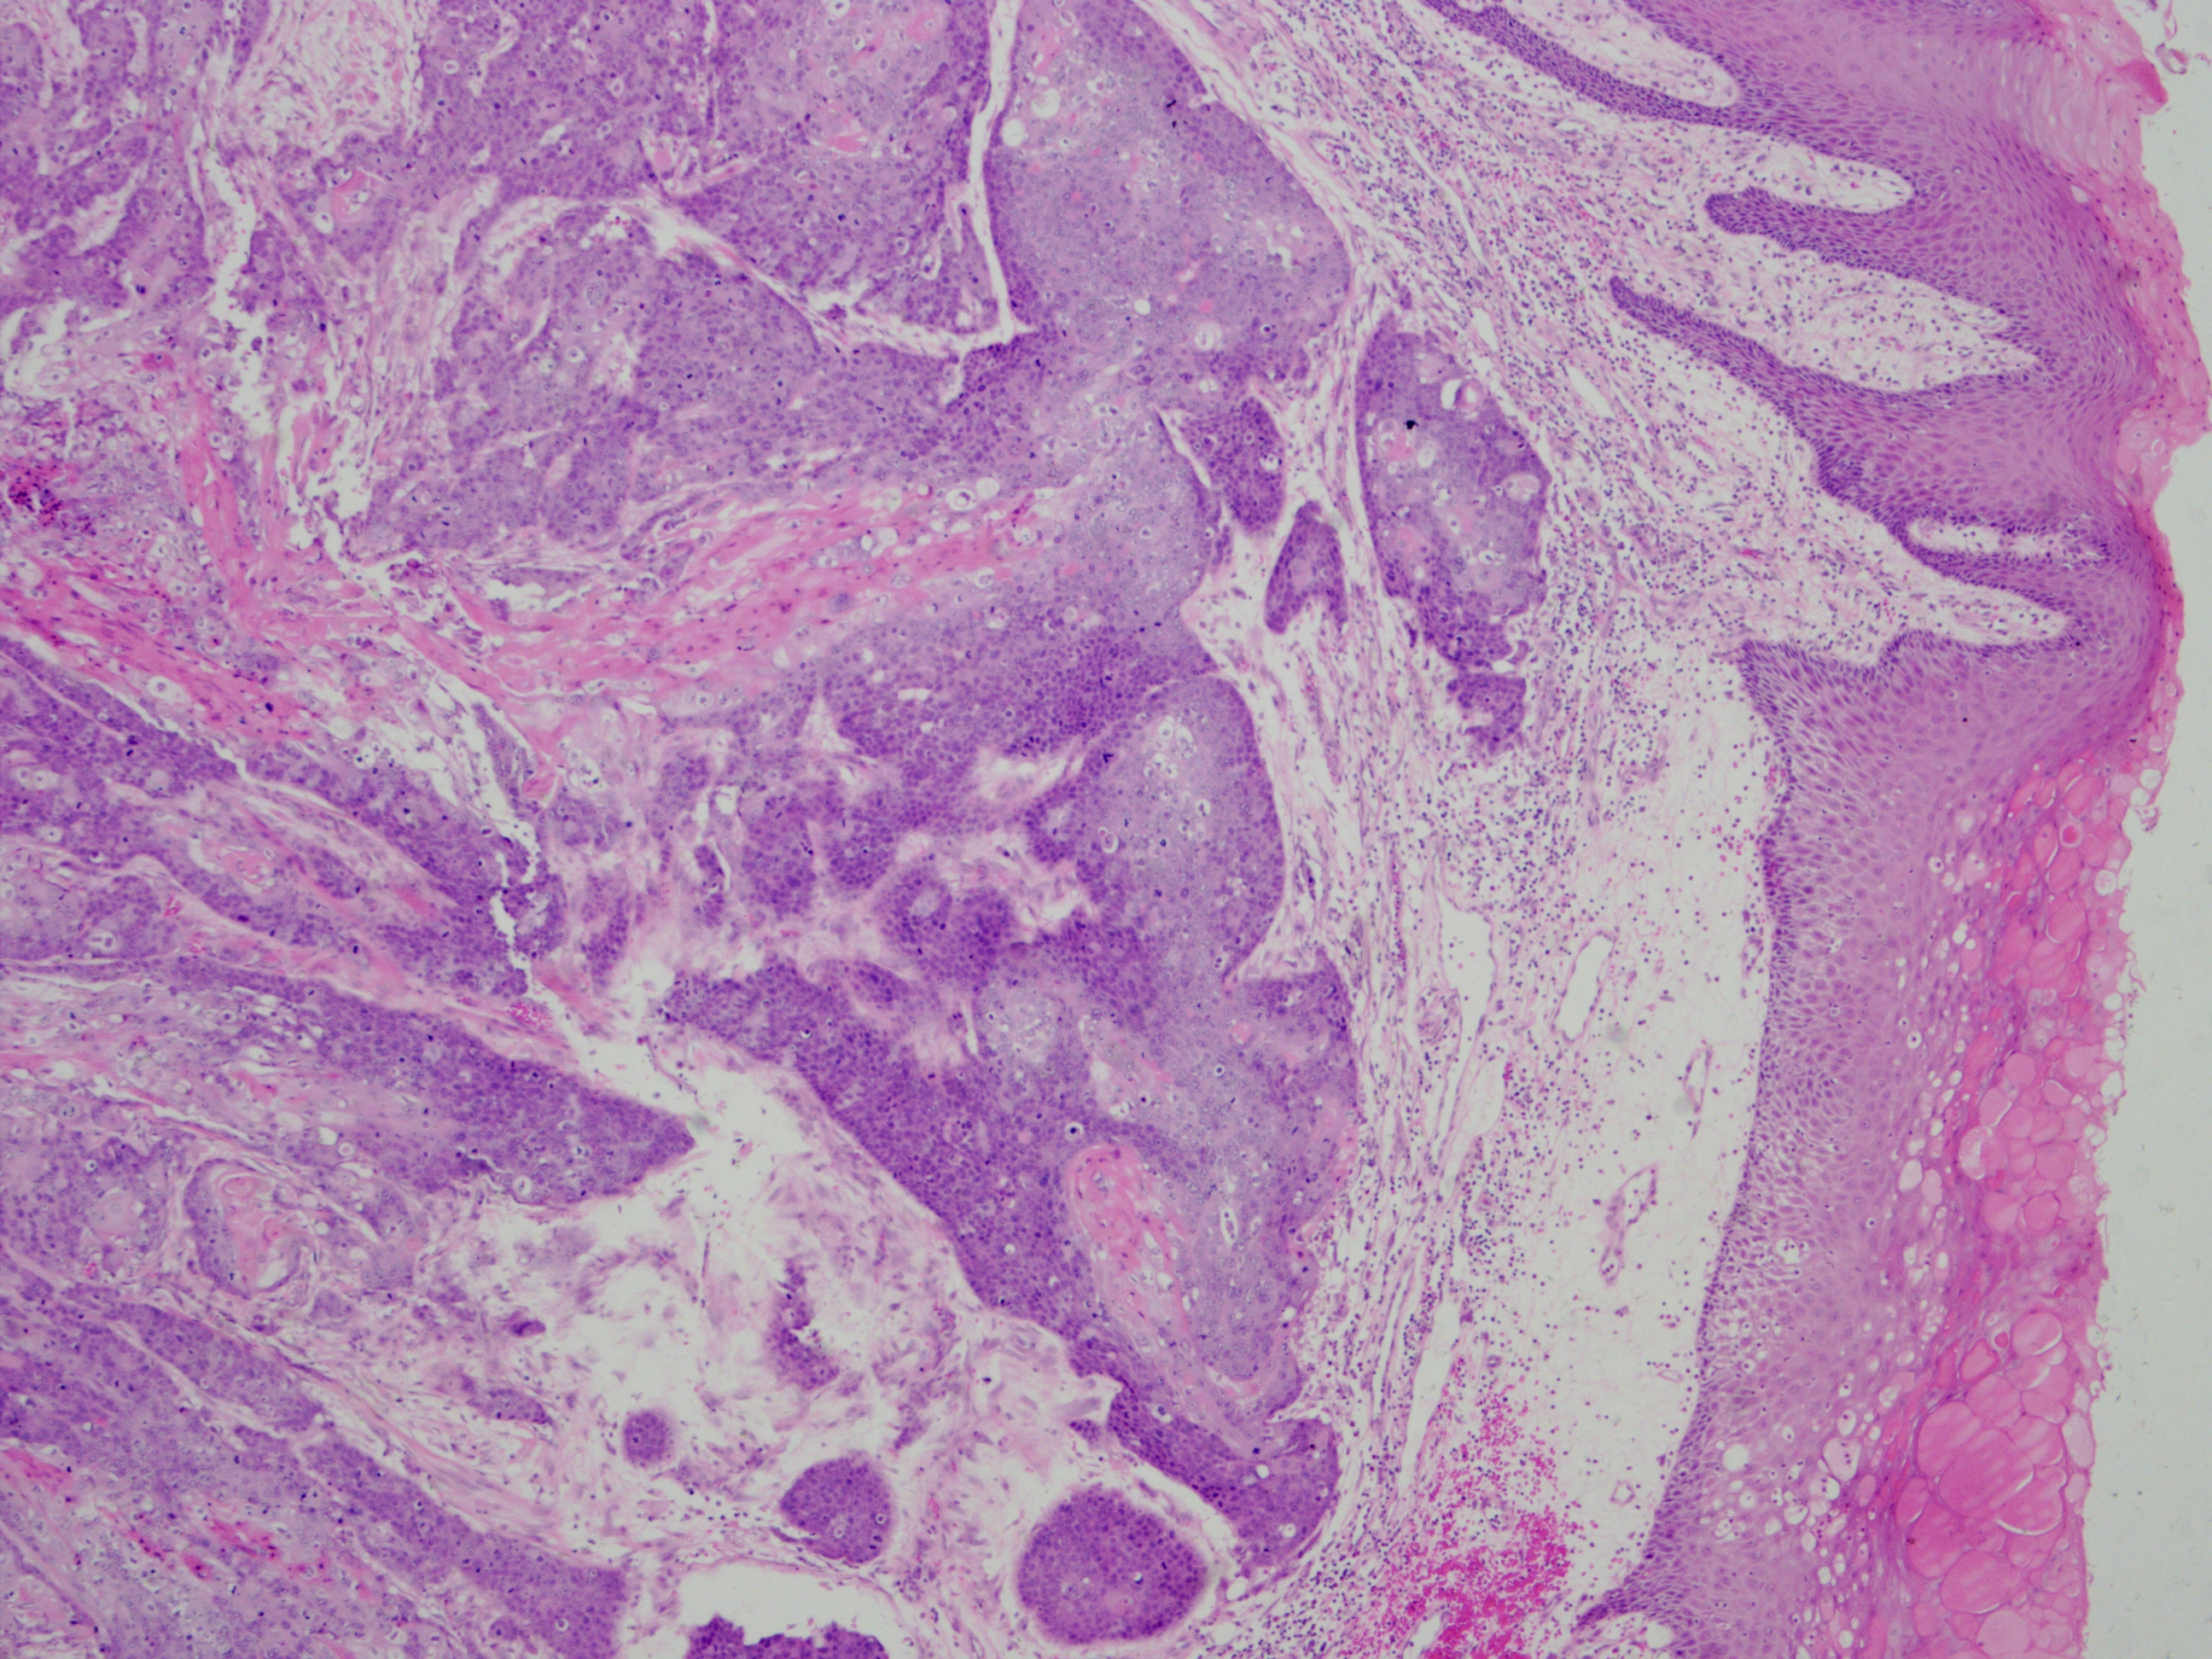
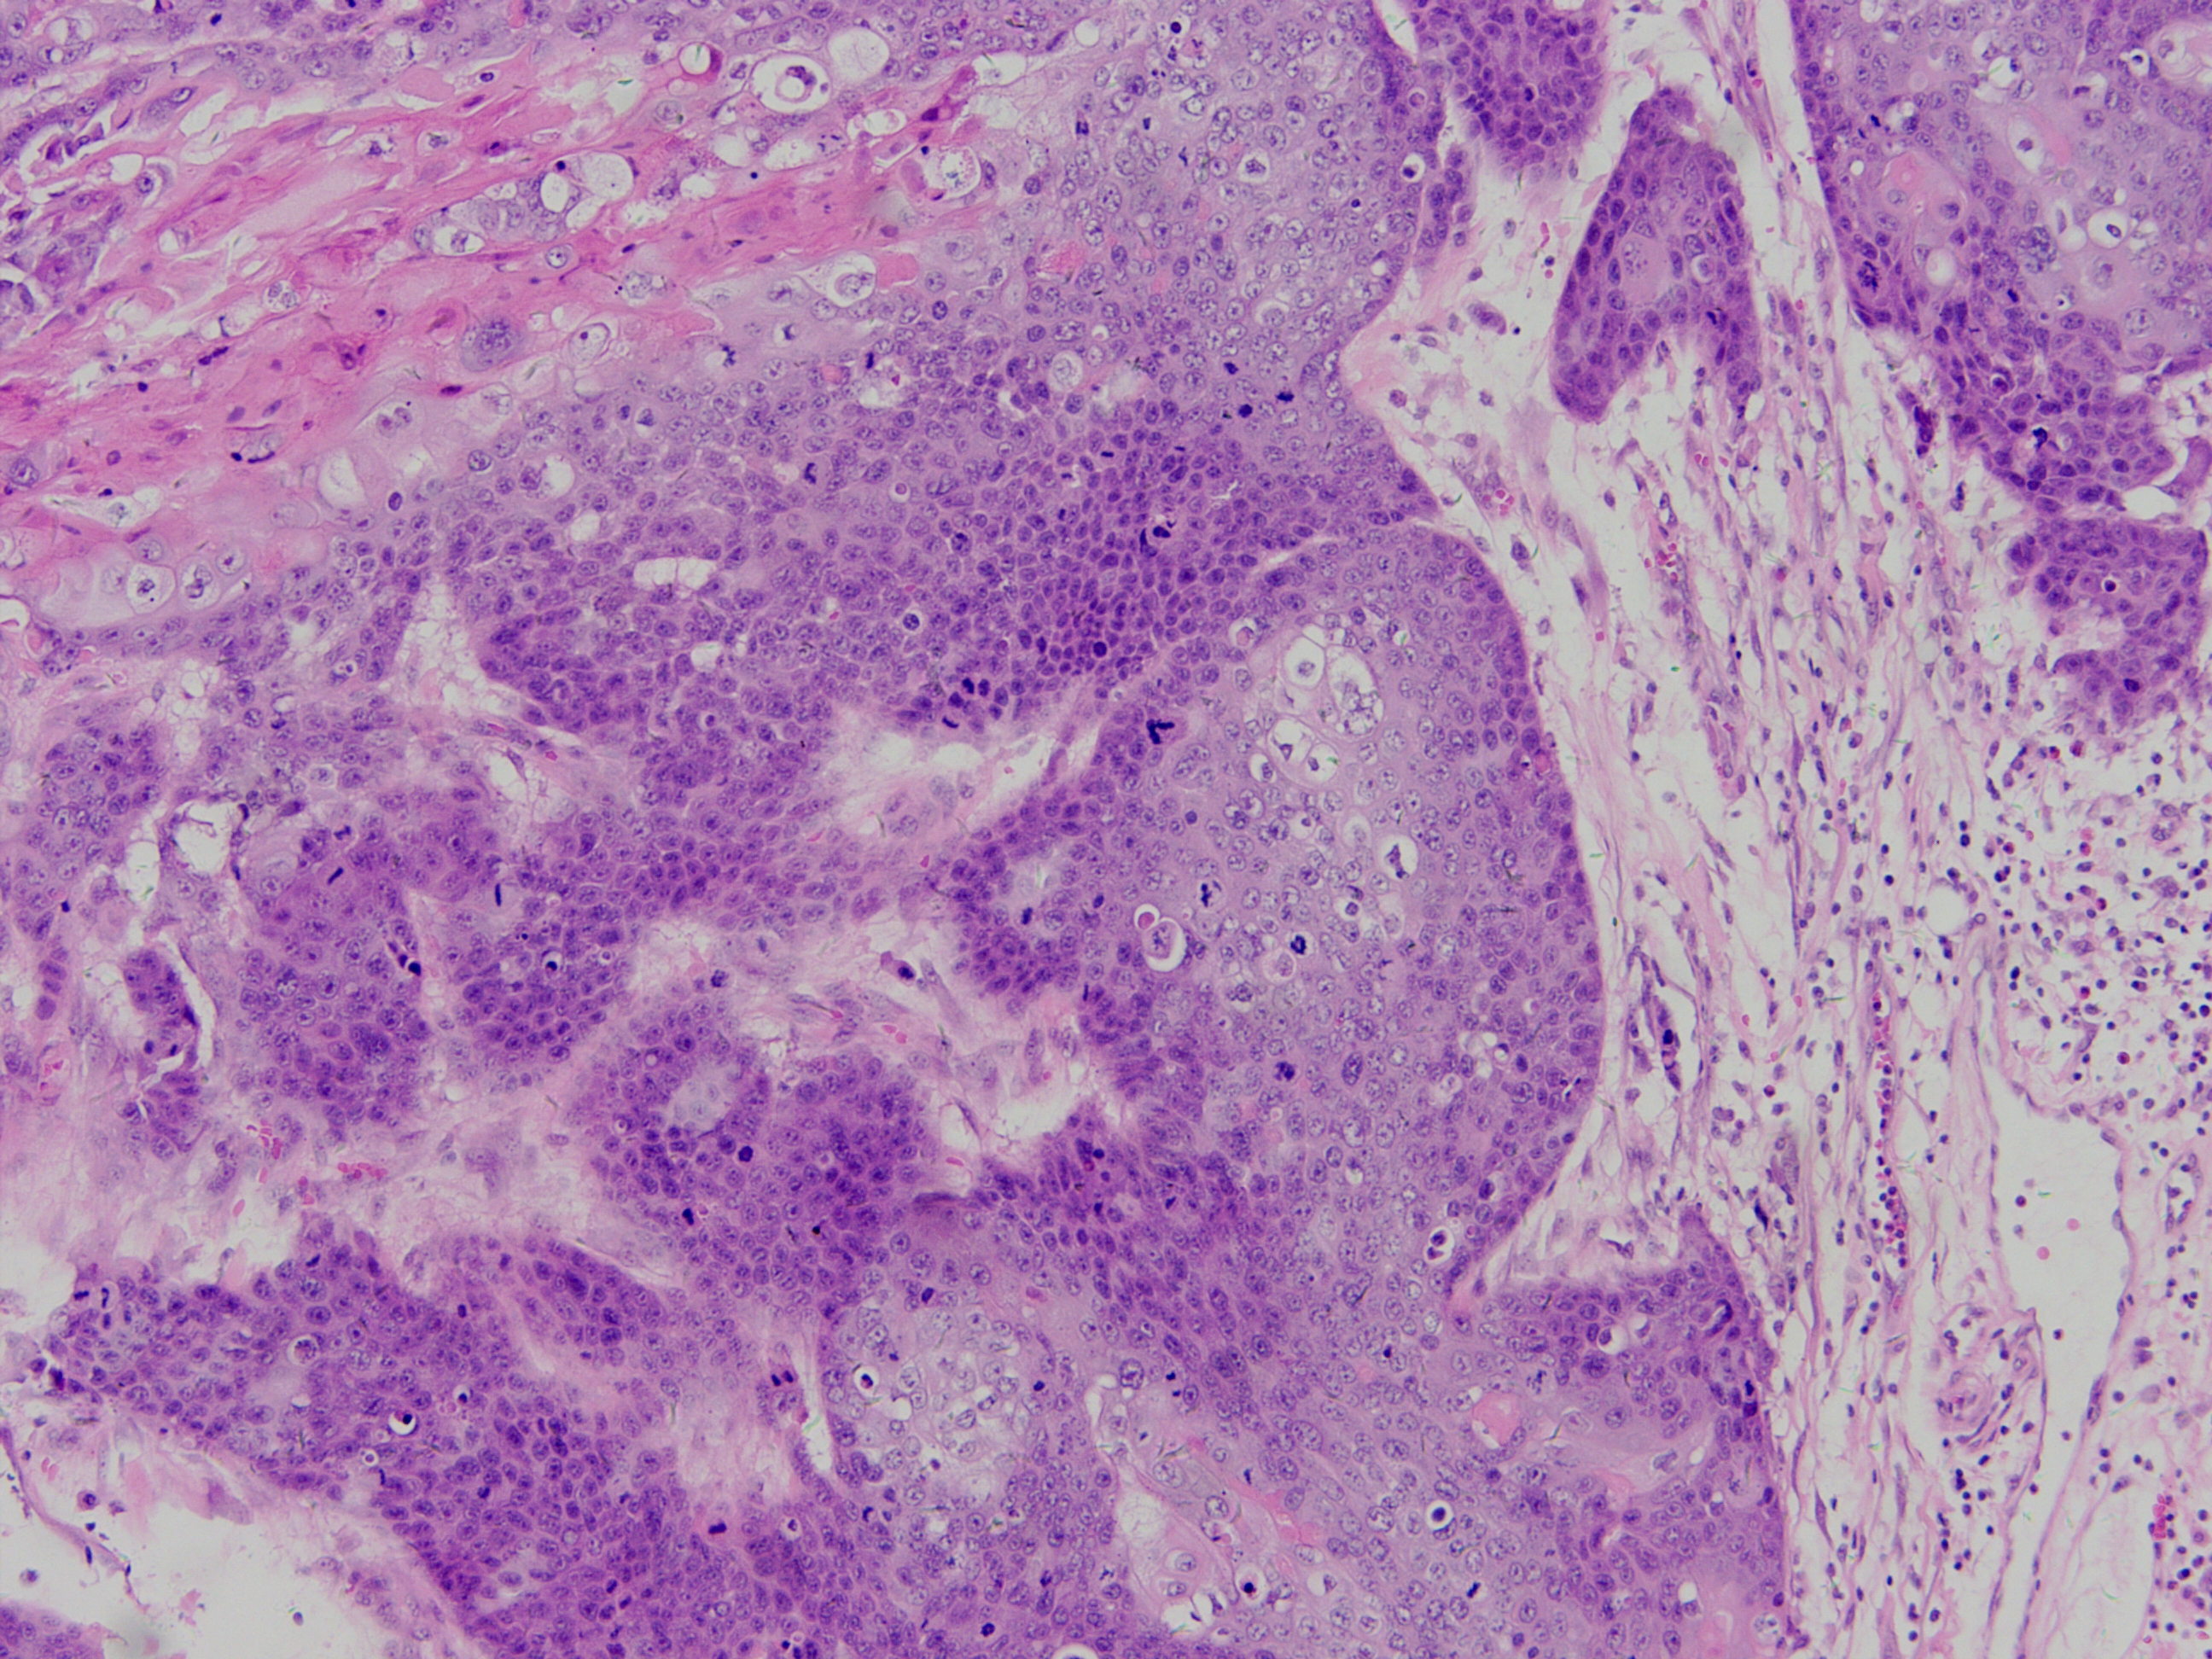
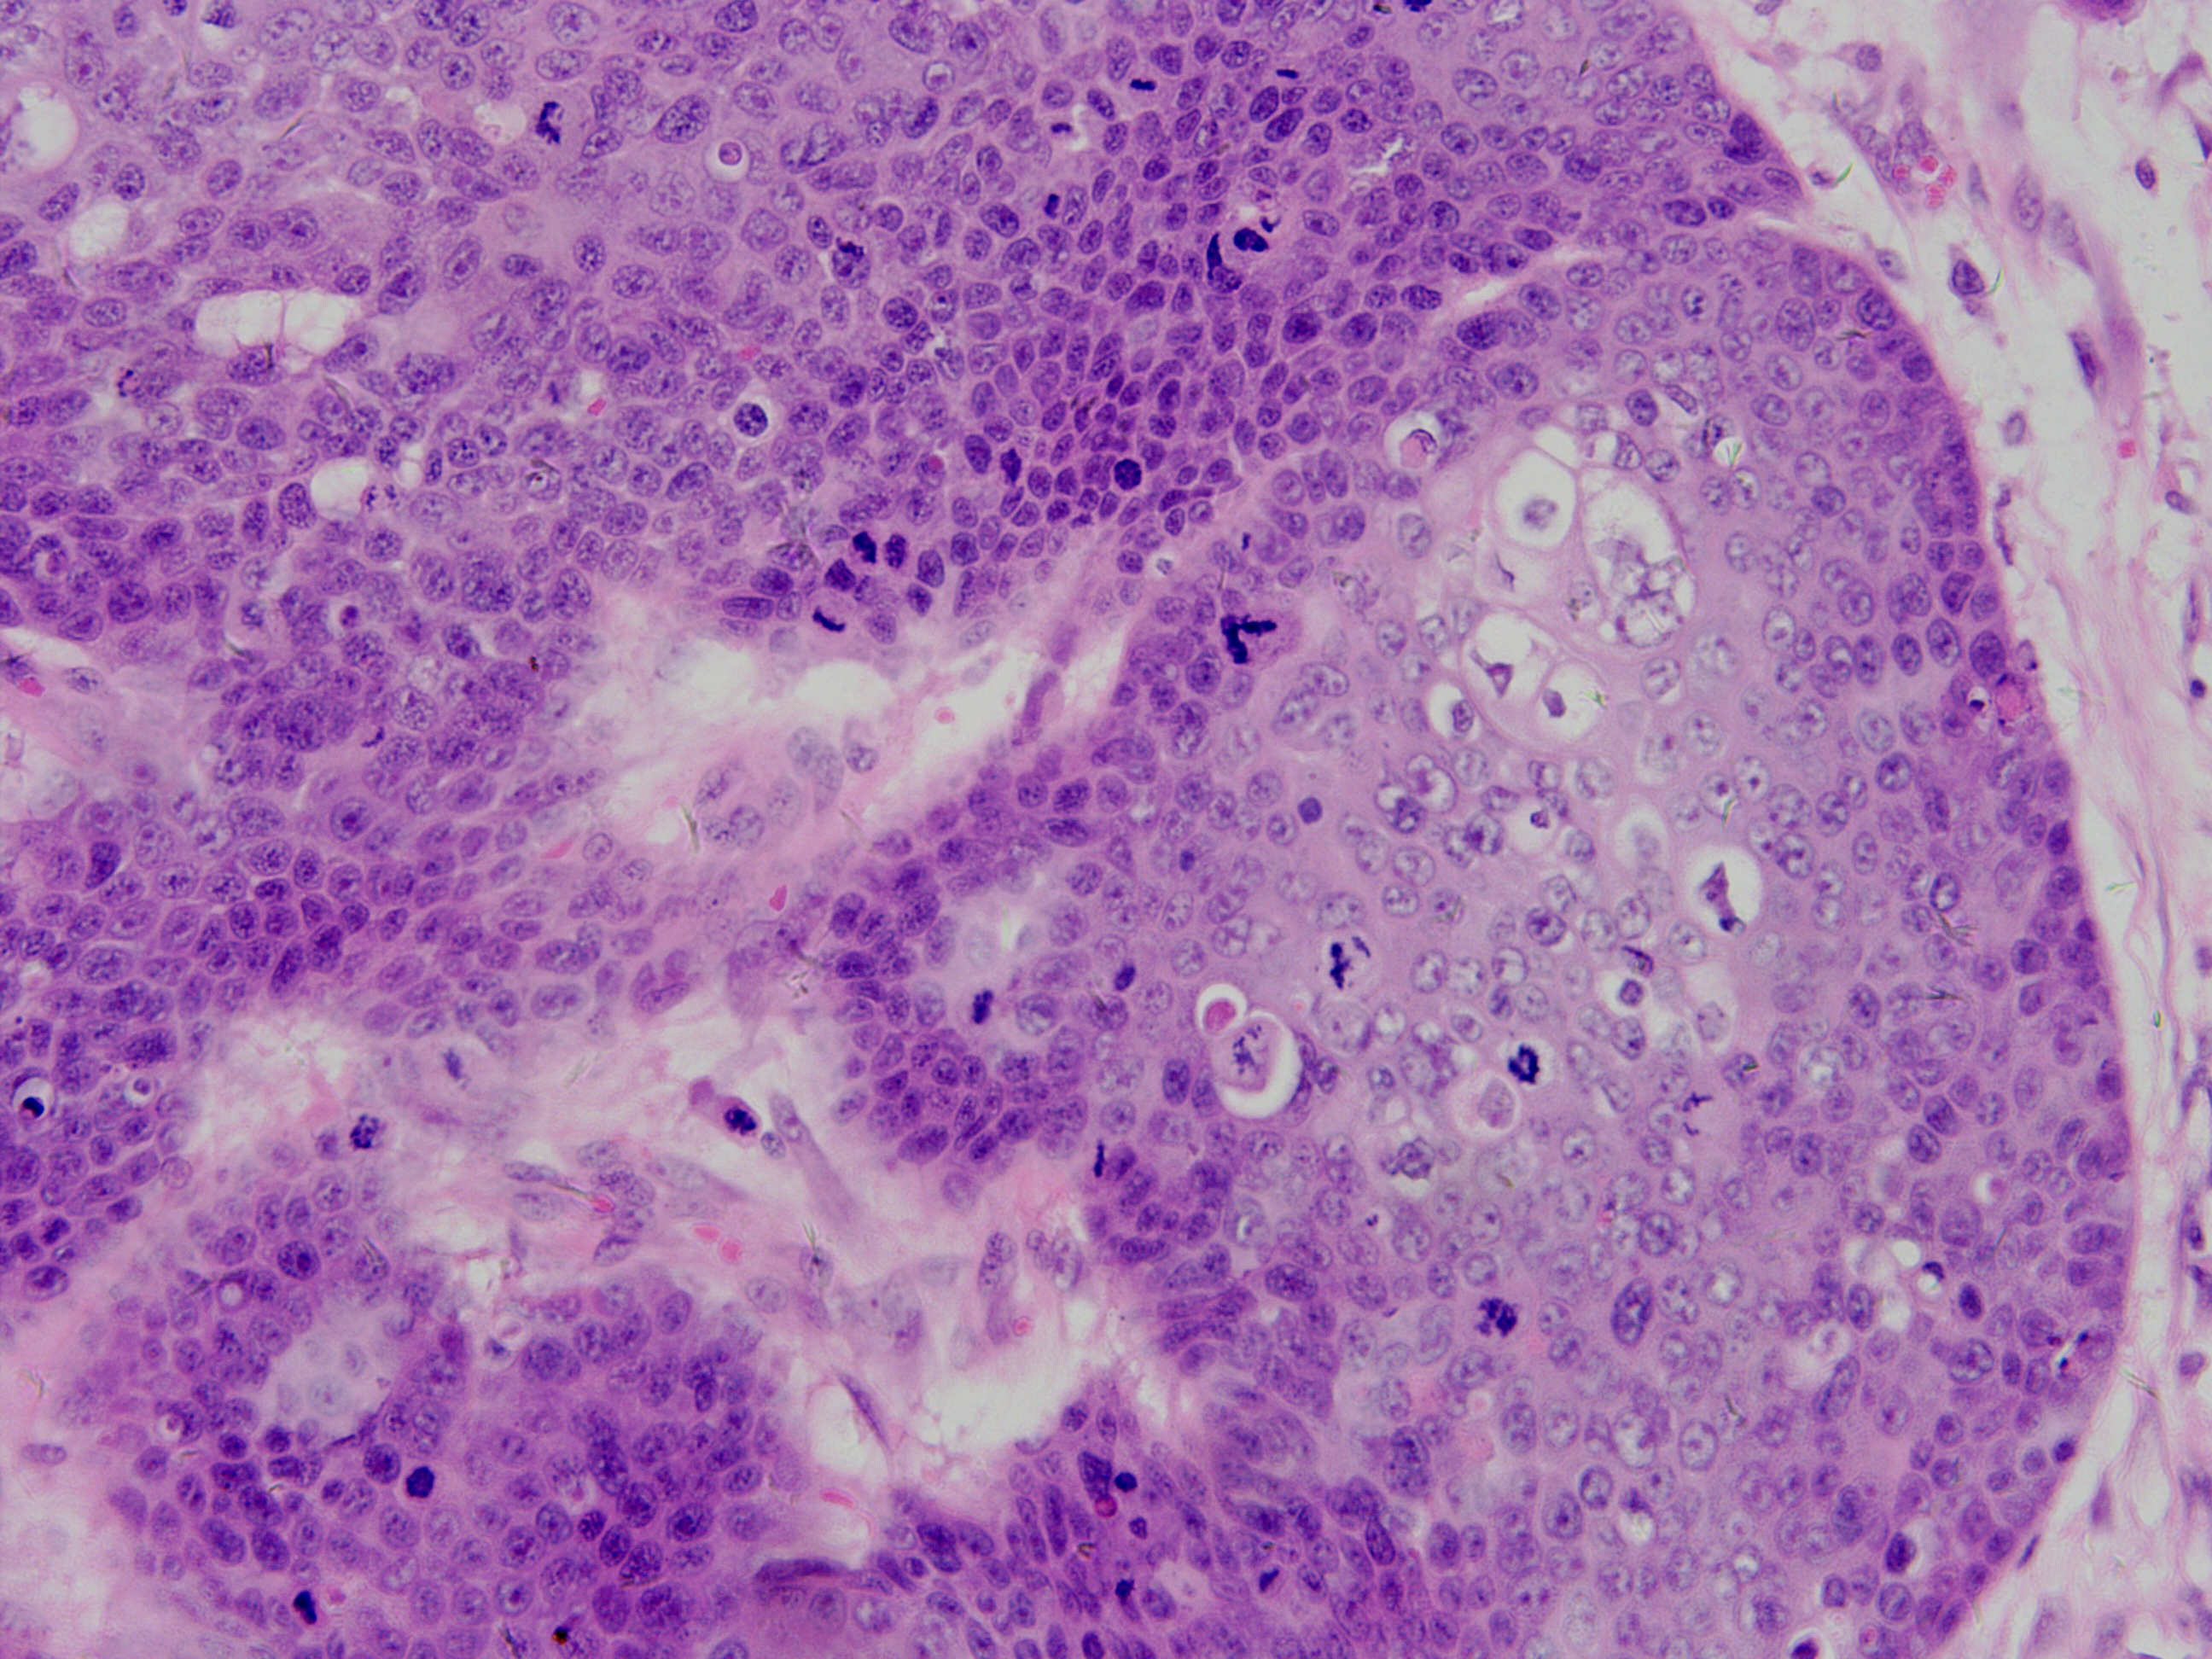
Histology of a lesion of the tongue (H&E). The pathologist photographed the lesion at total magnifications of 40×, 100× and 200×, in that order.
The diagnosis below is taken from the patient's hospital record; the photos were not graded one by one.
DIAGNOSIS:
Moderately differentiated squamous cell carcinoma (G2).